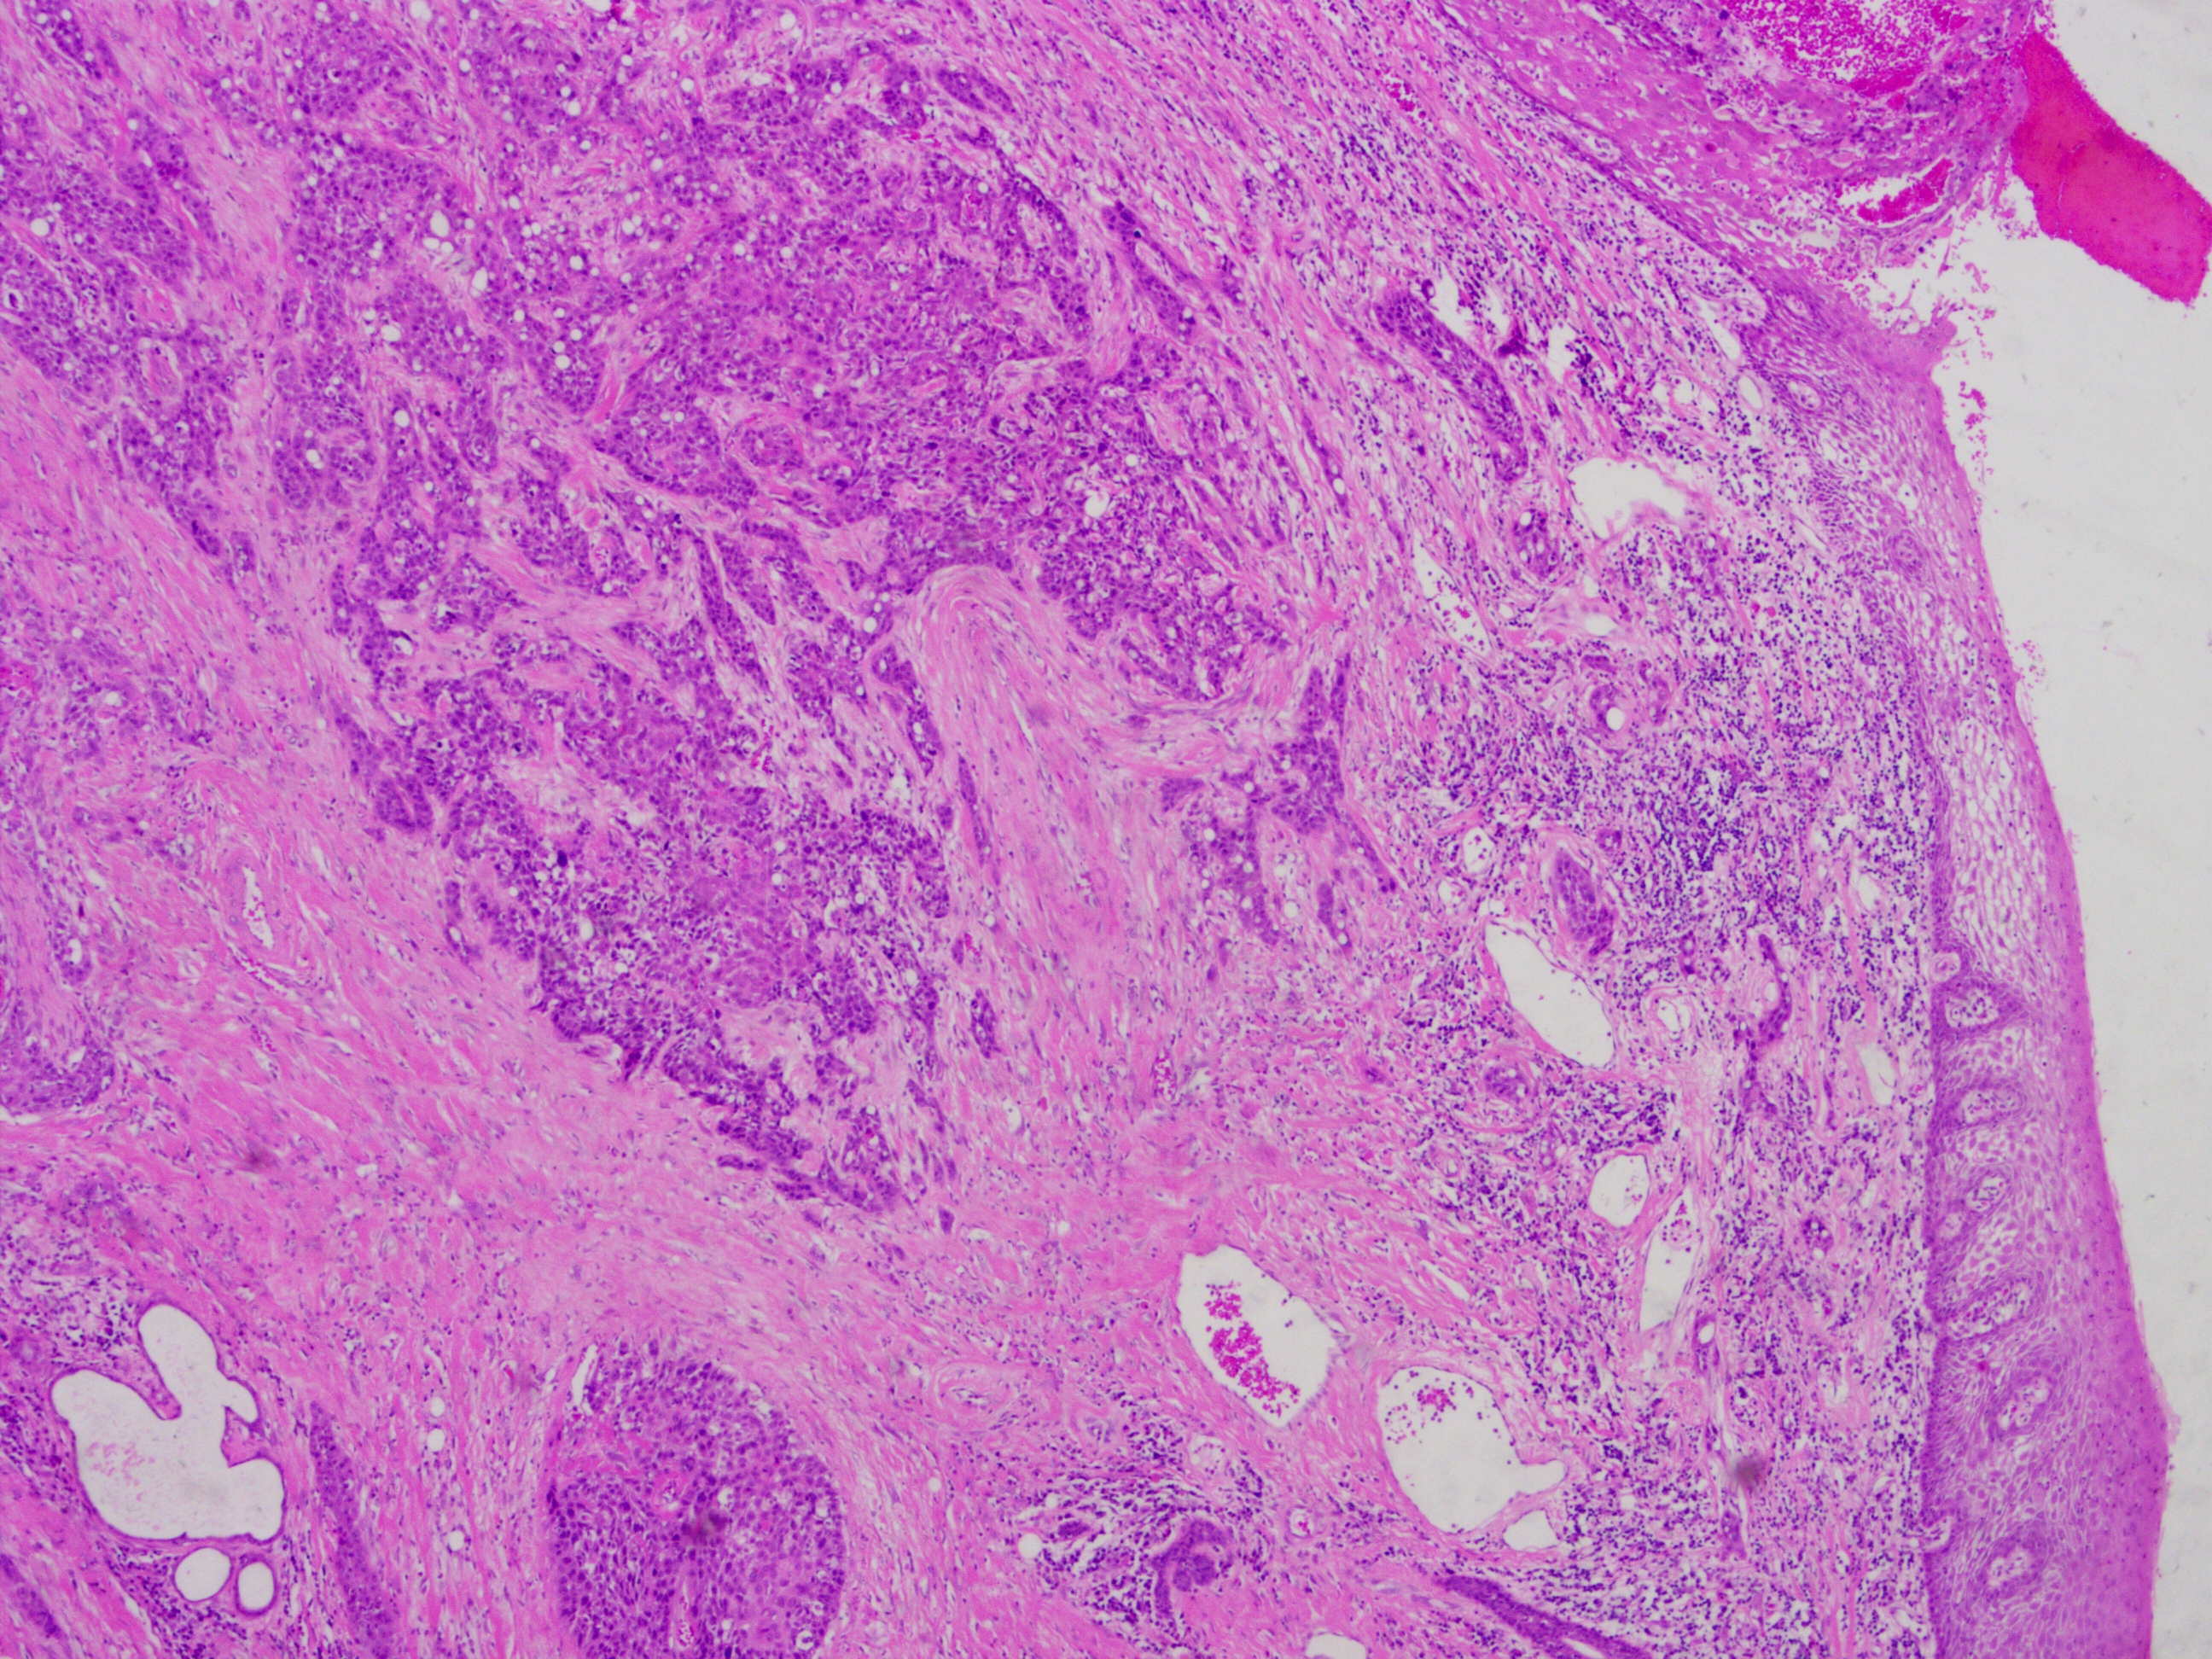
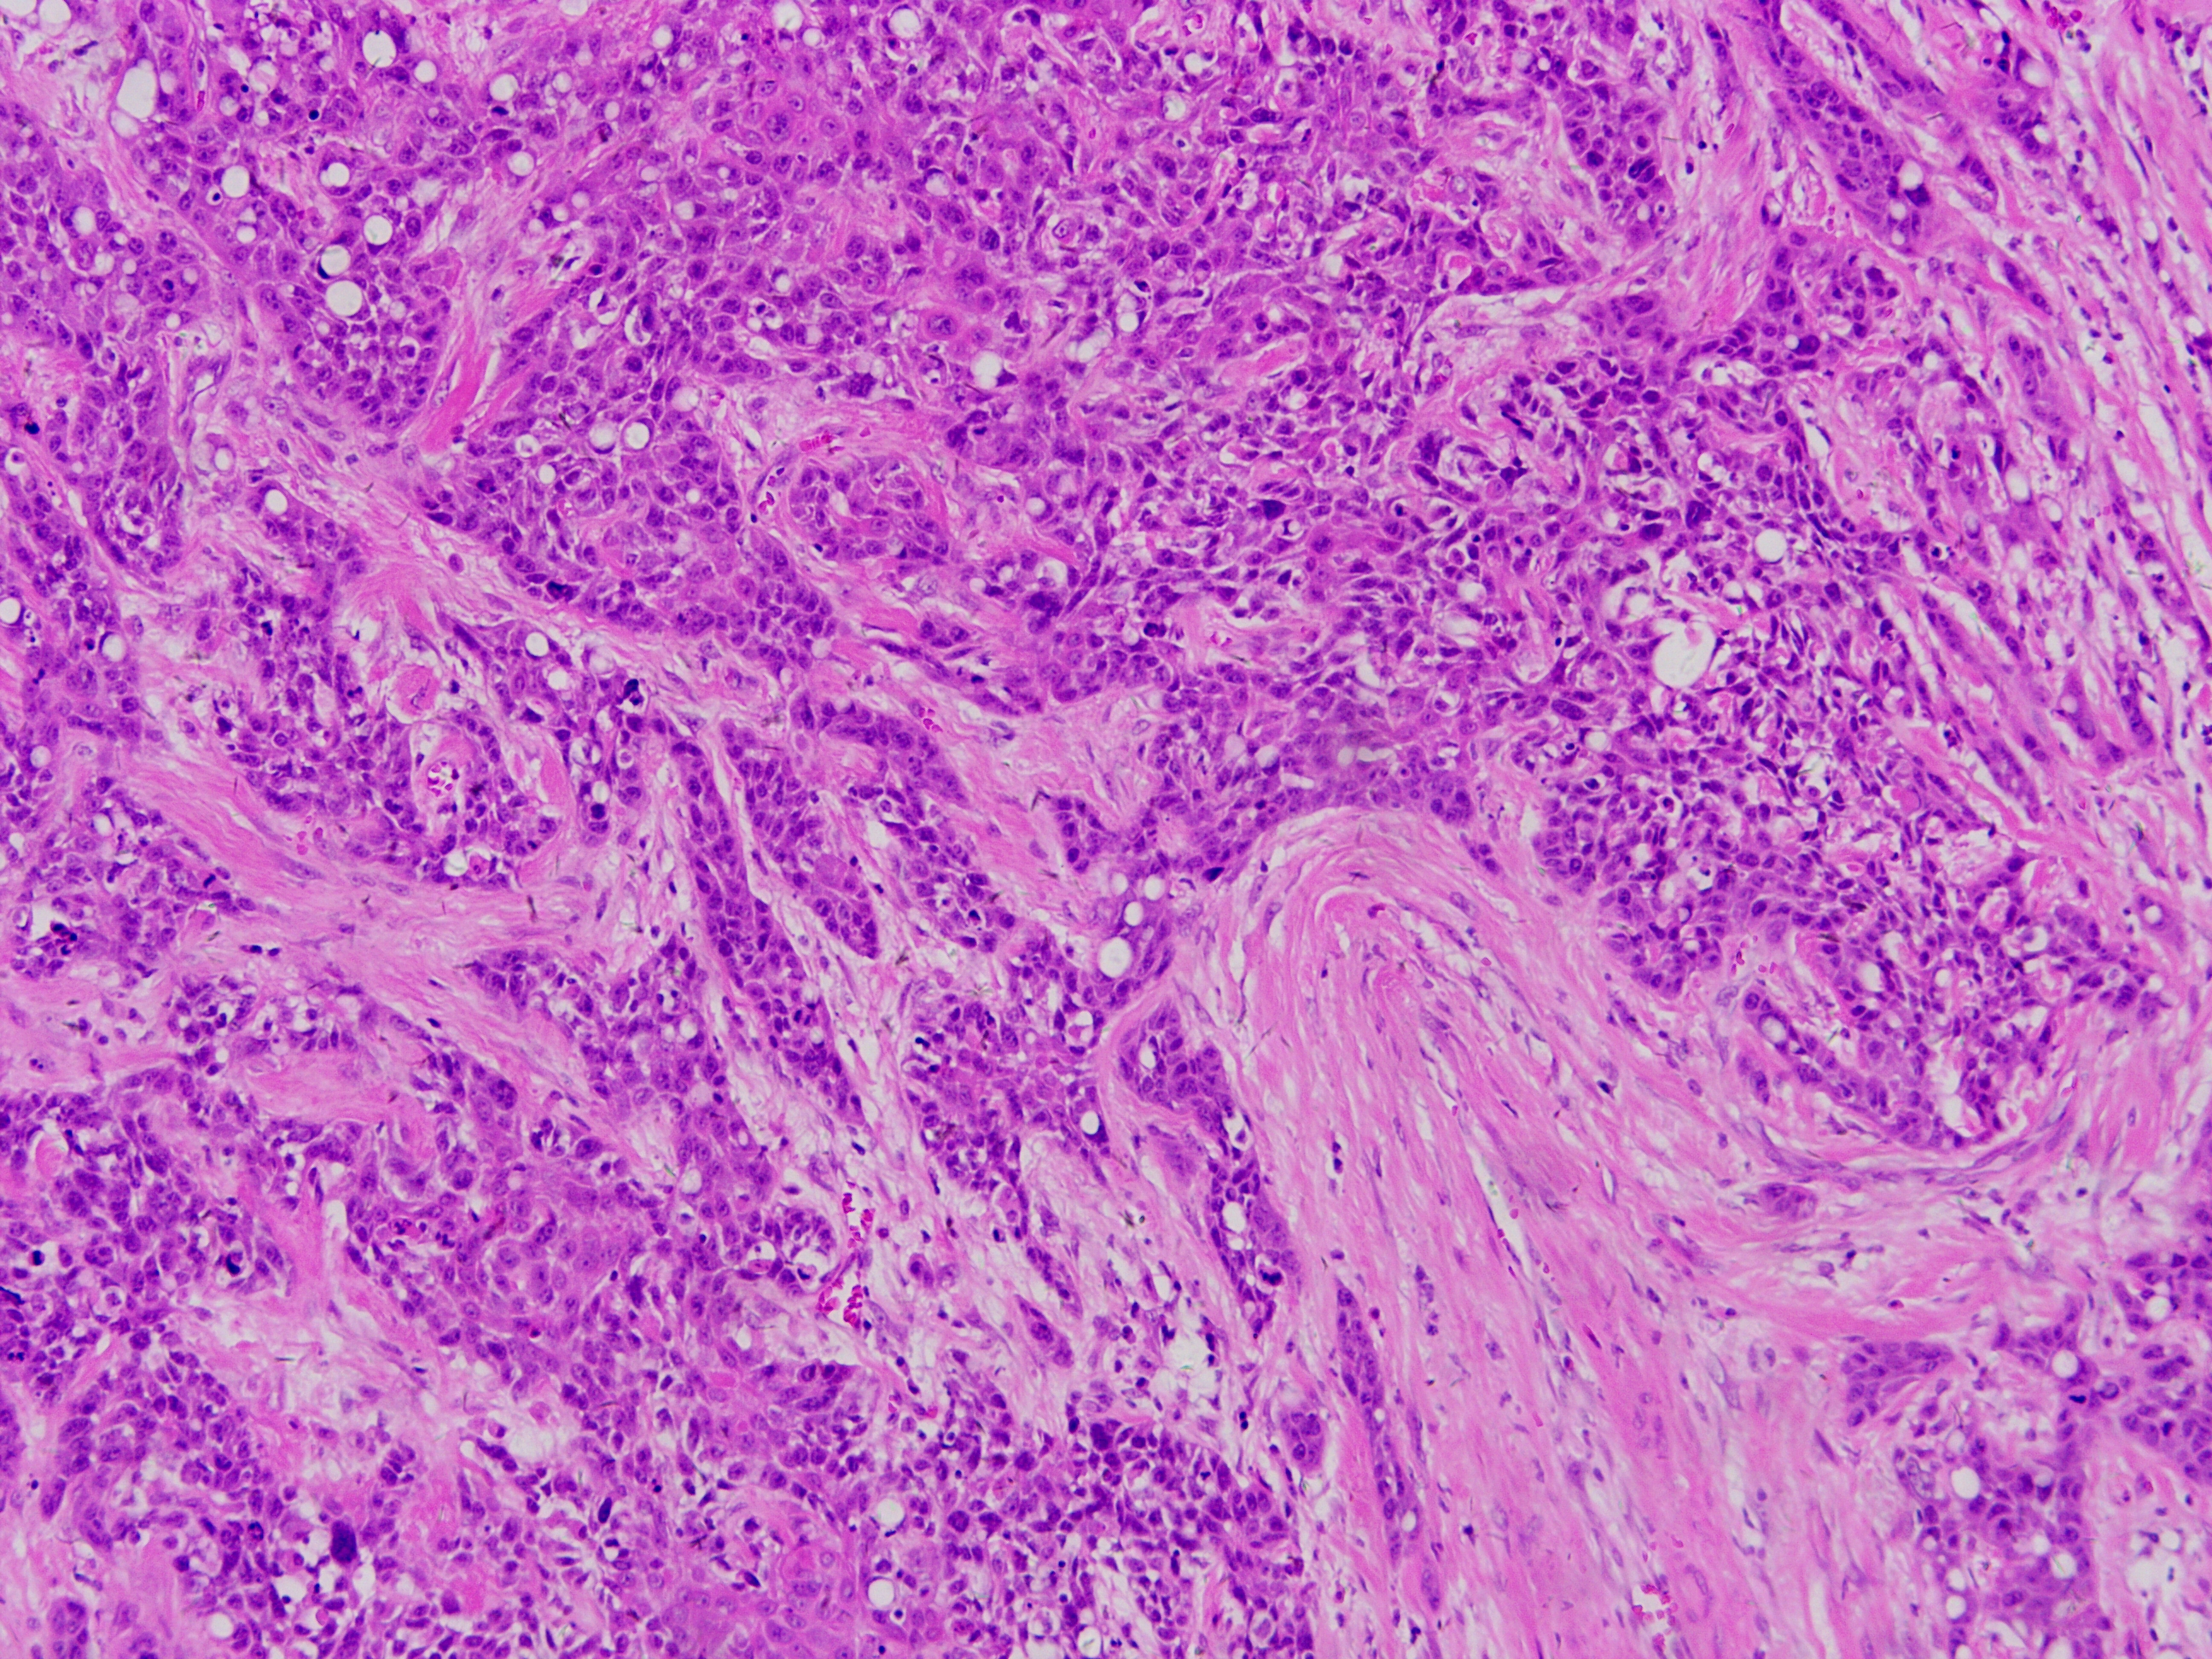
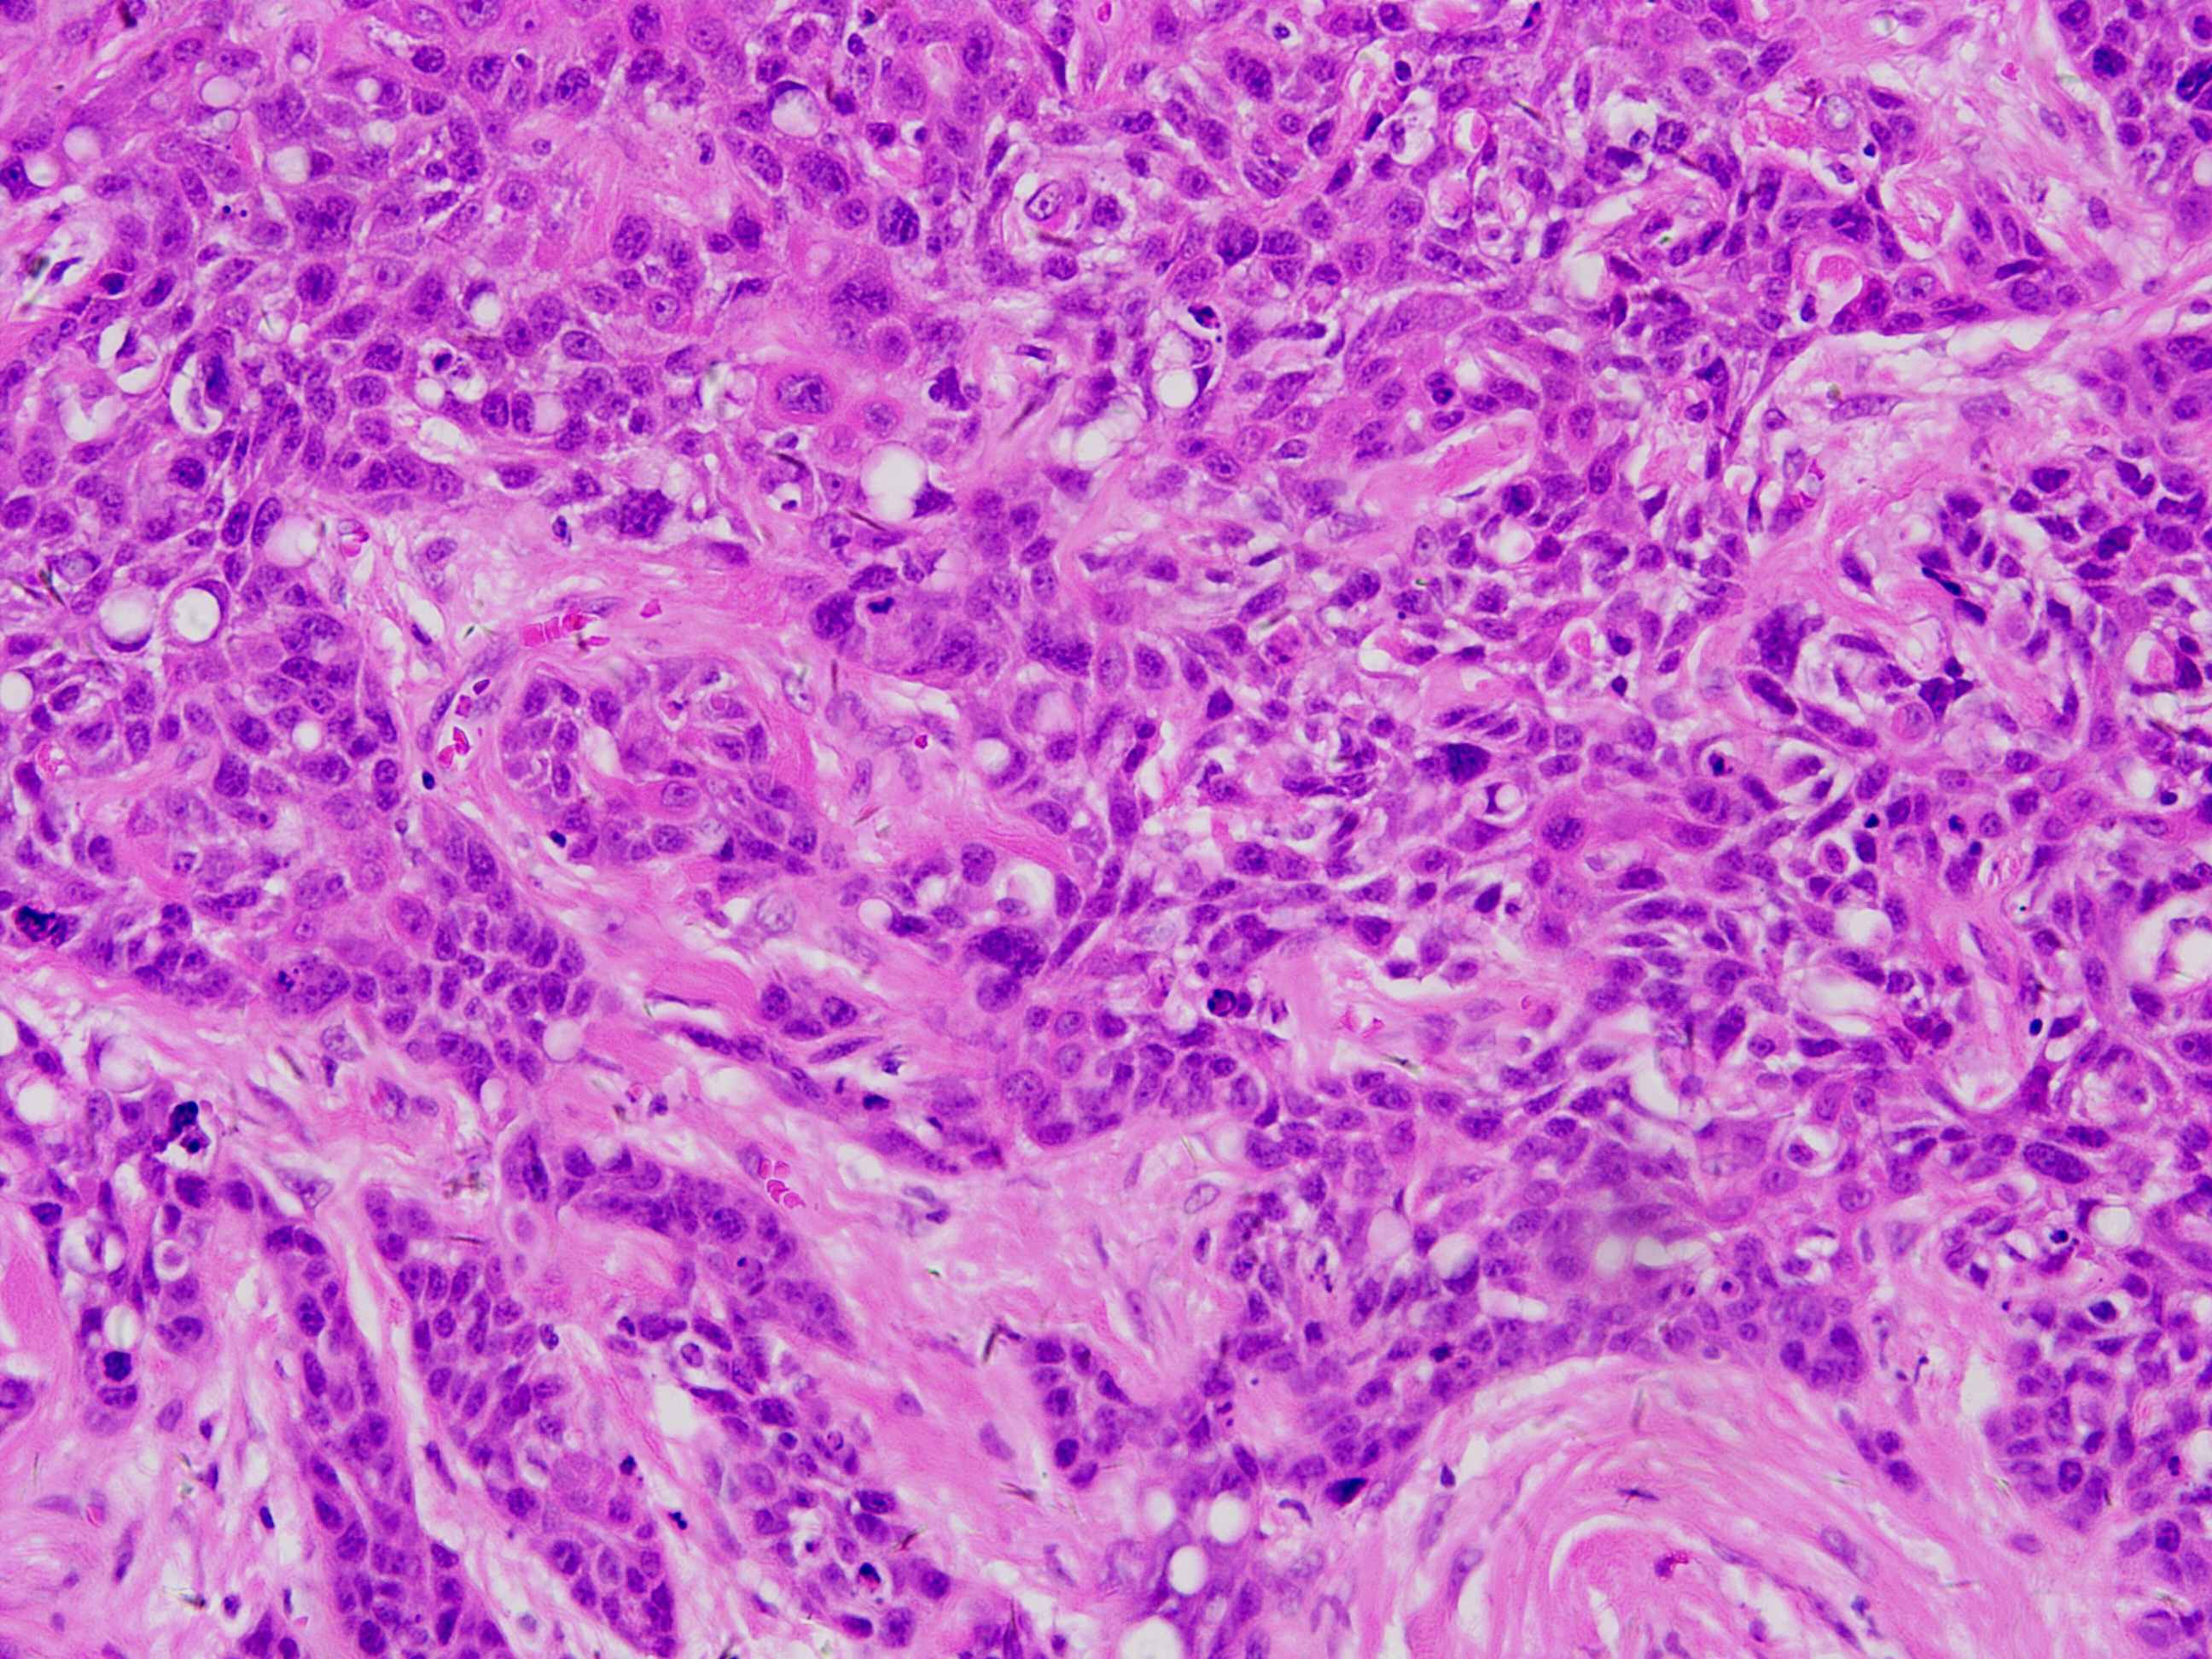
Hematoxylin and eosin section from the tongue, with the lesion photographed through the microscope.
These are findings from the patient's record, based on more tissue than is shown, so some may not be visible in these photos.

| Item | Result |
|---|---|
| Diagnosis | oral squamous cell carcinoma |
| Differentiation | poorly differentiated |
| Intravascular tumor emboli | present |
| Perineural invasion | present |
| Metastasis to head and neck lymph nodes | present |
| Surgical margin | clear of tumor |